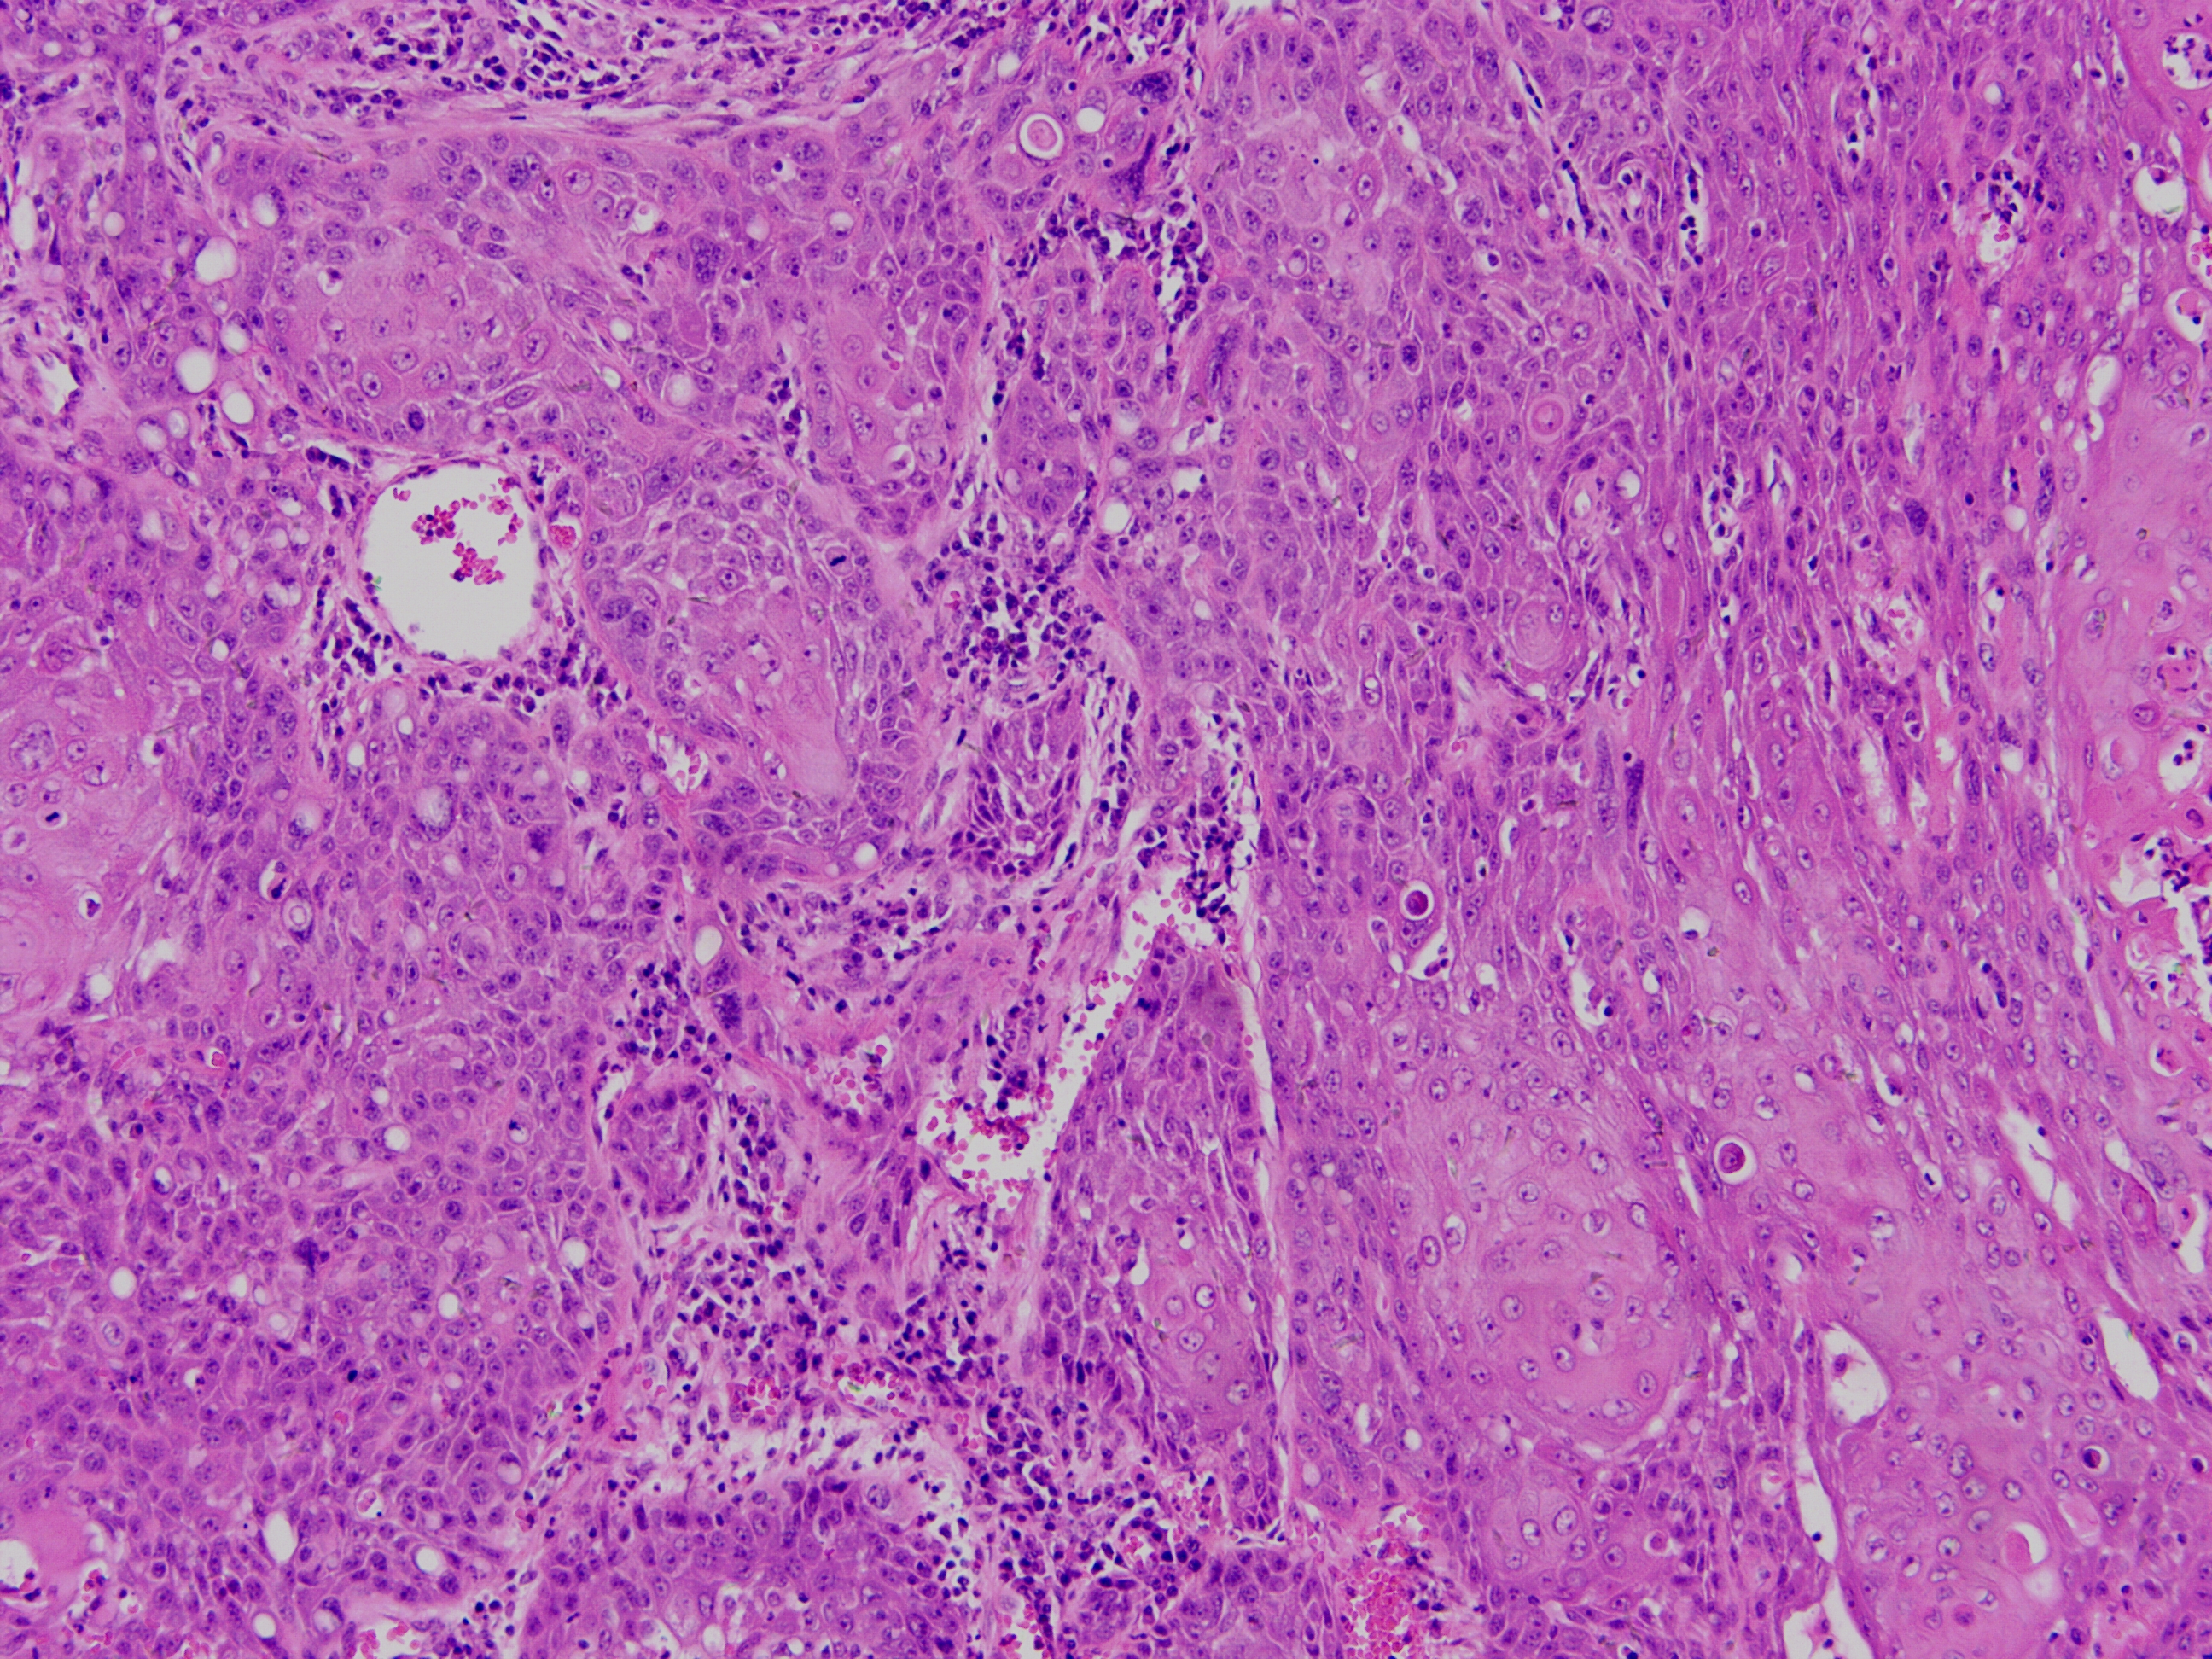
(H&E, ×100)
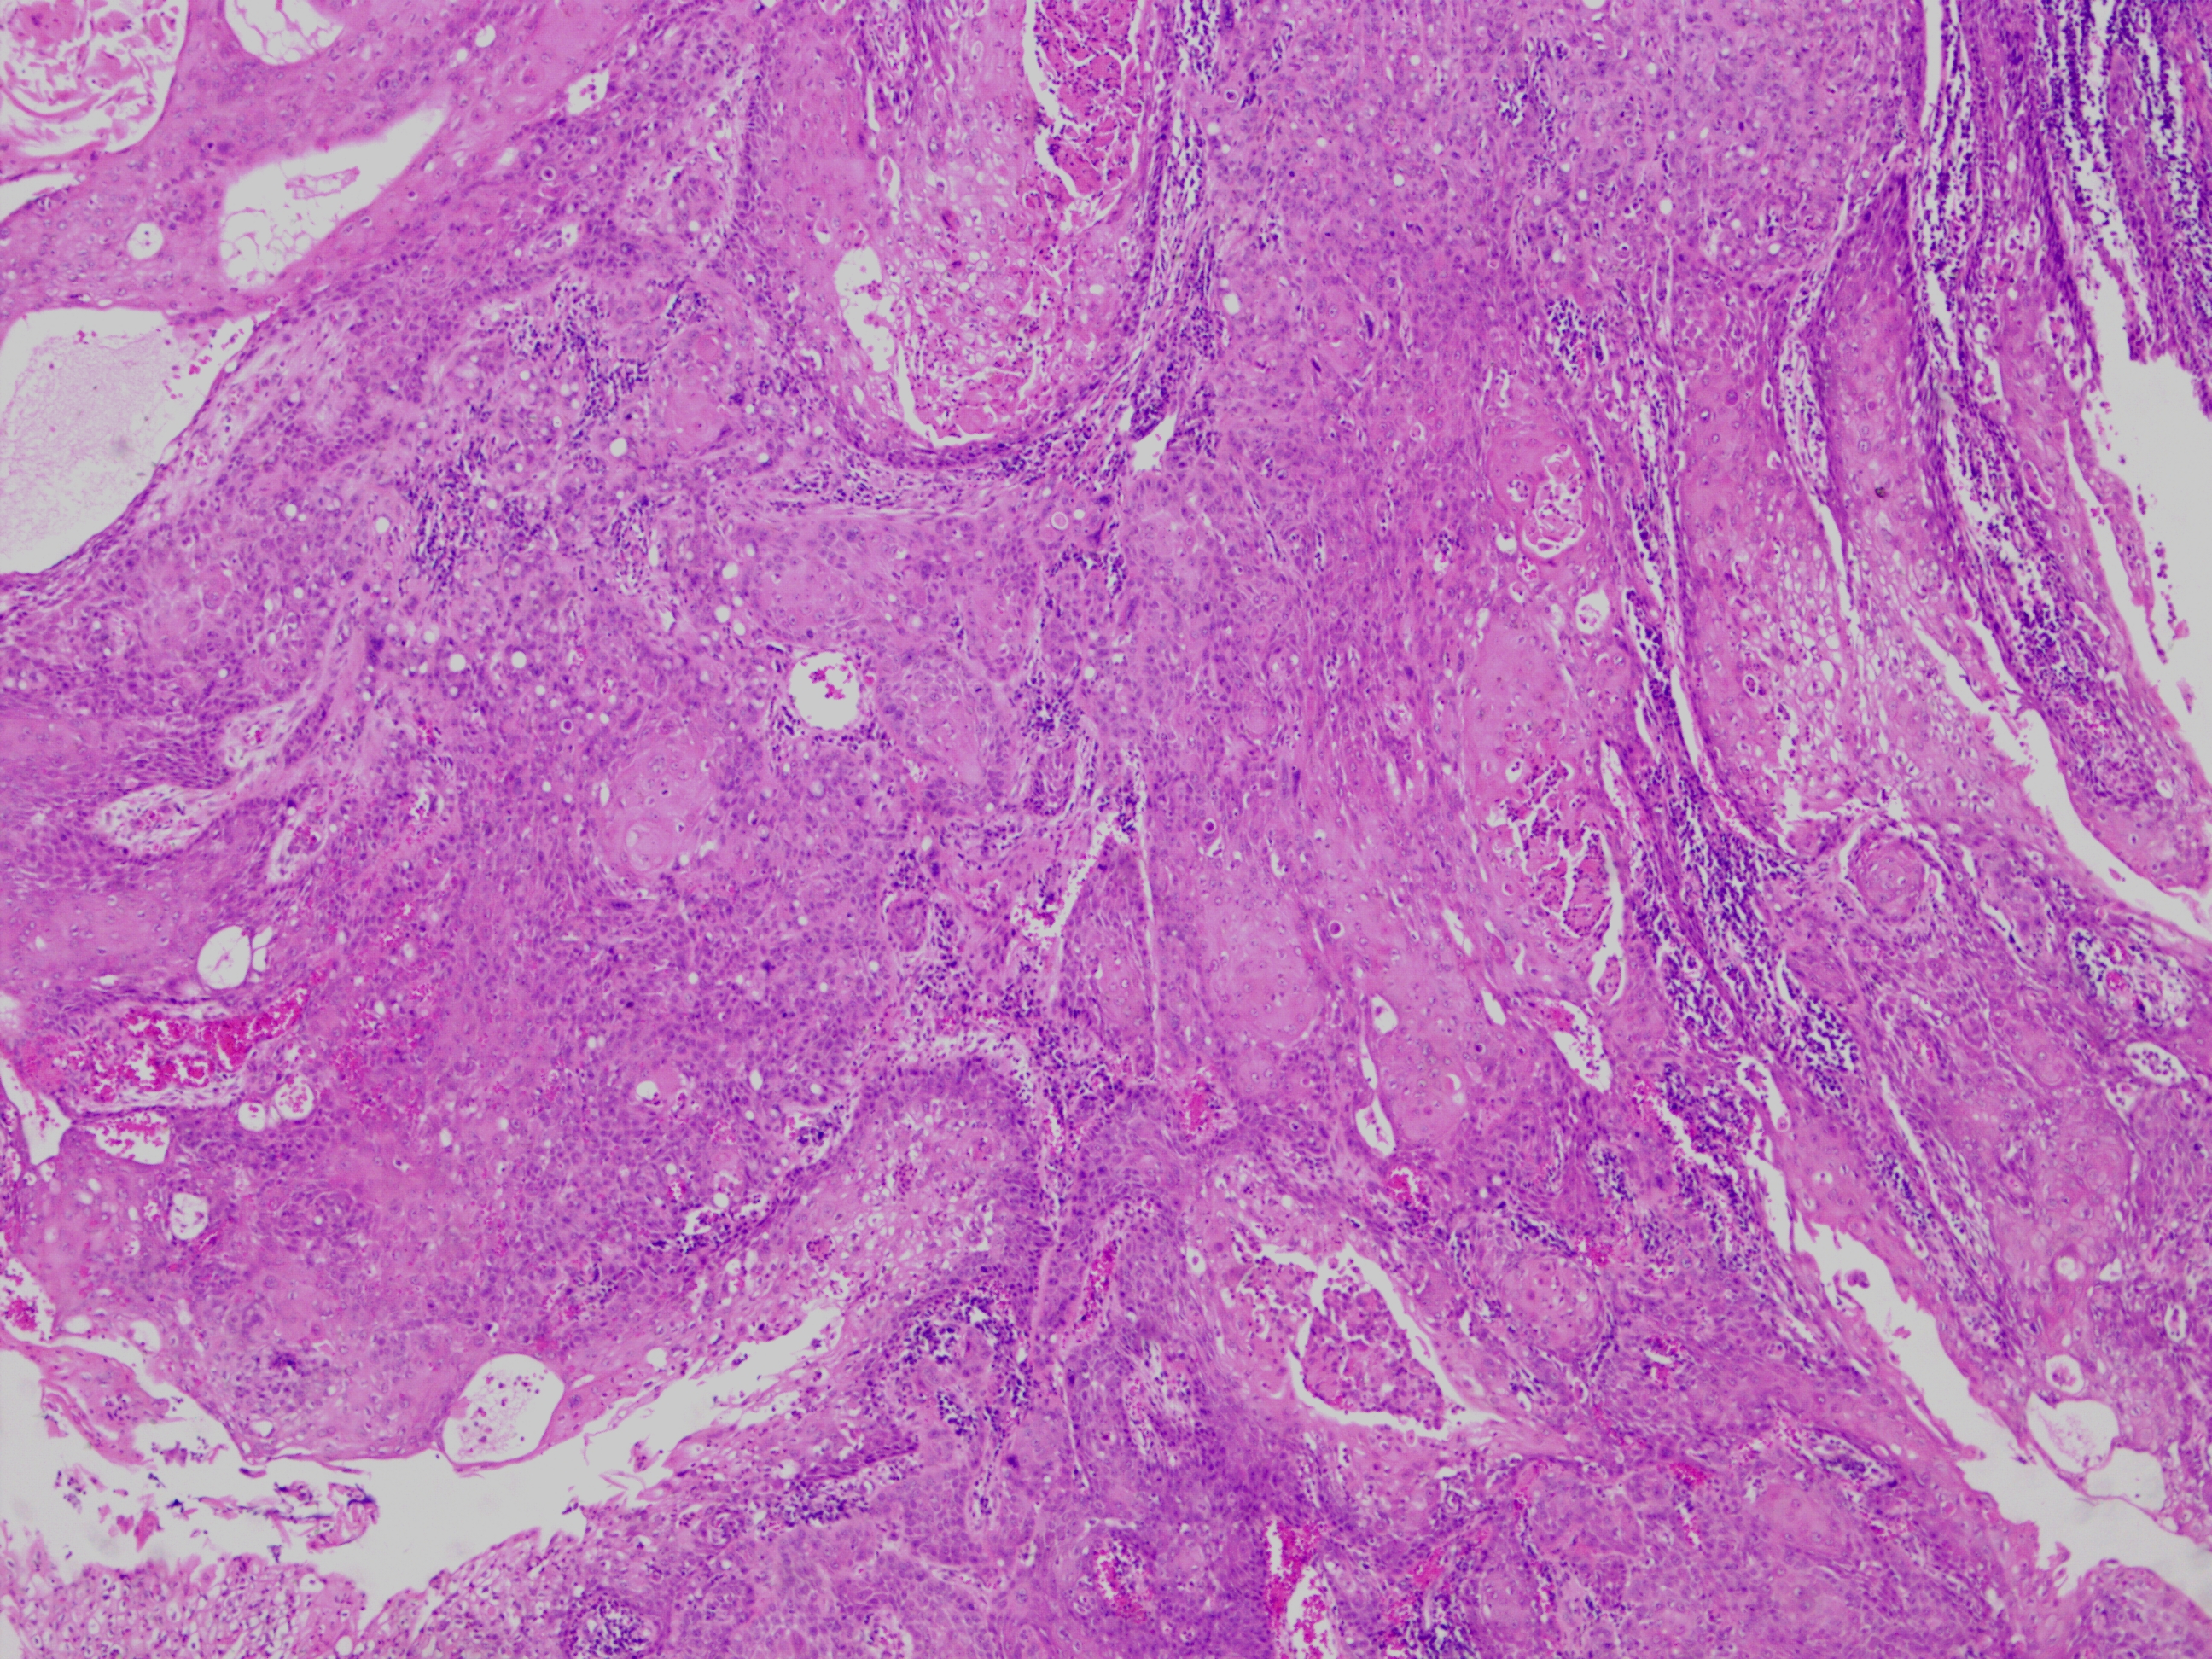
(H&E, ×40)
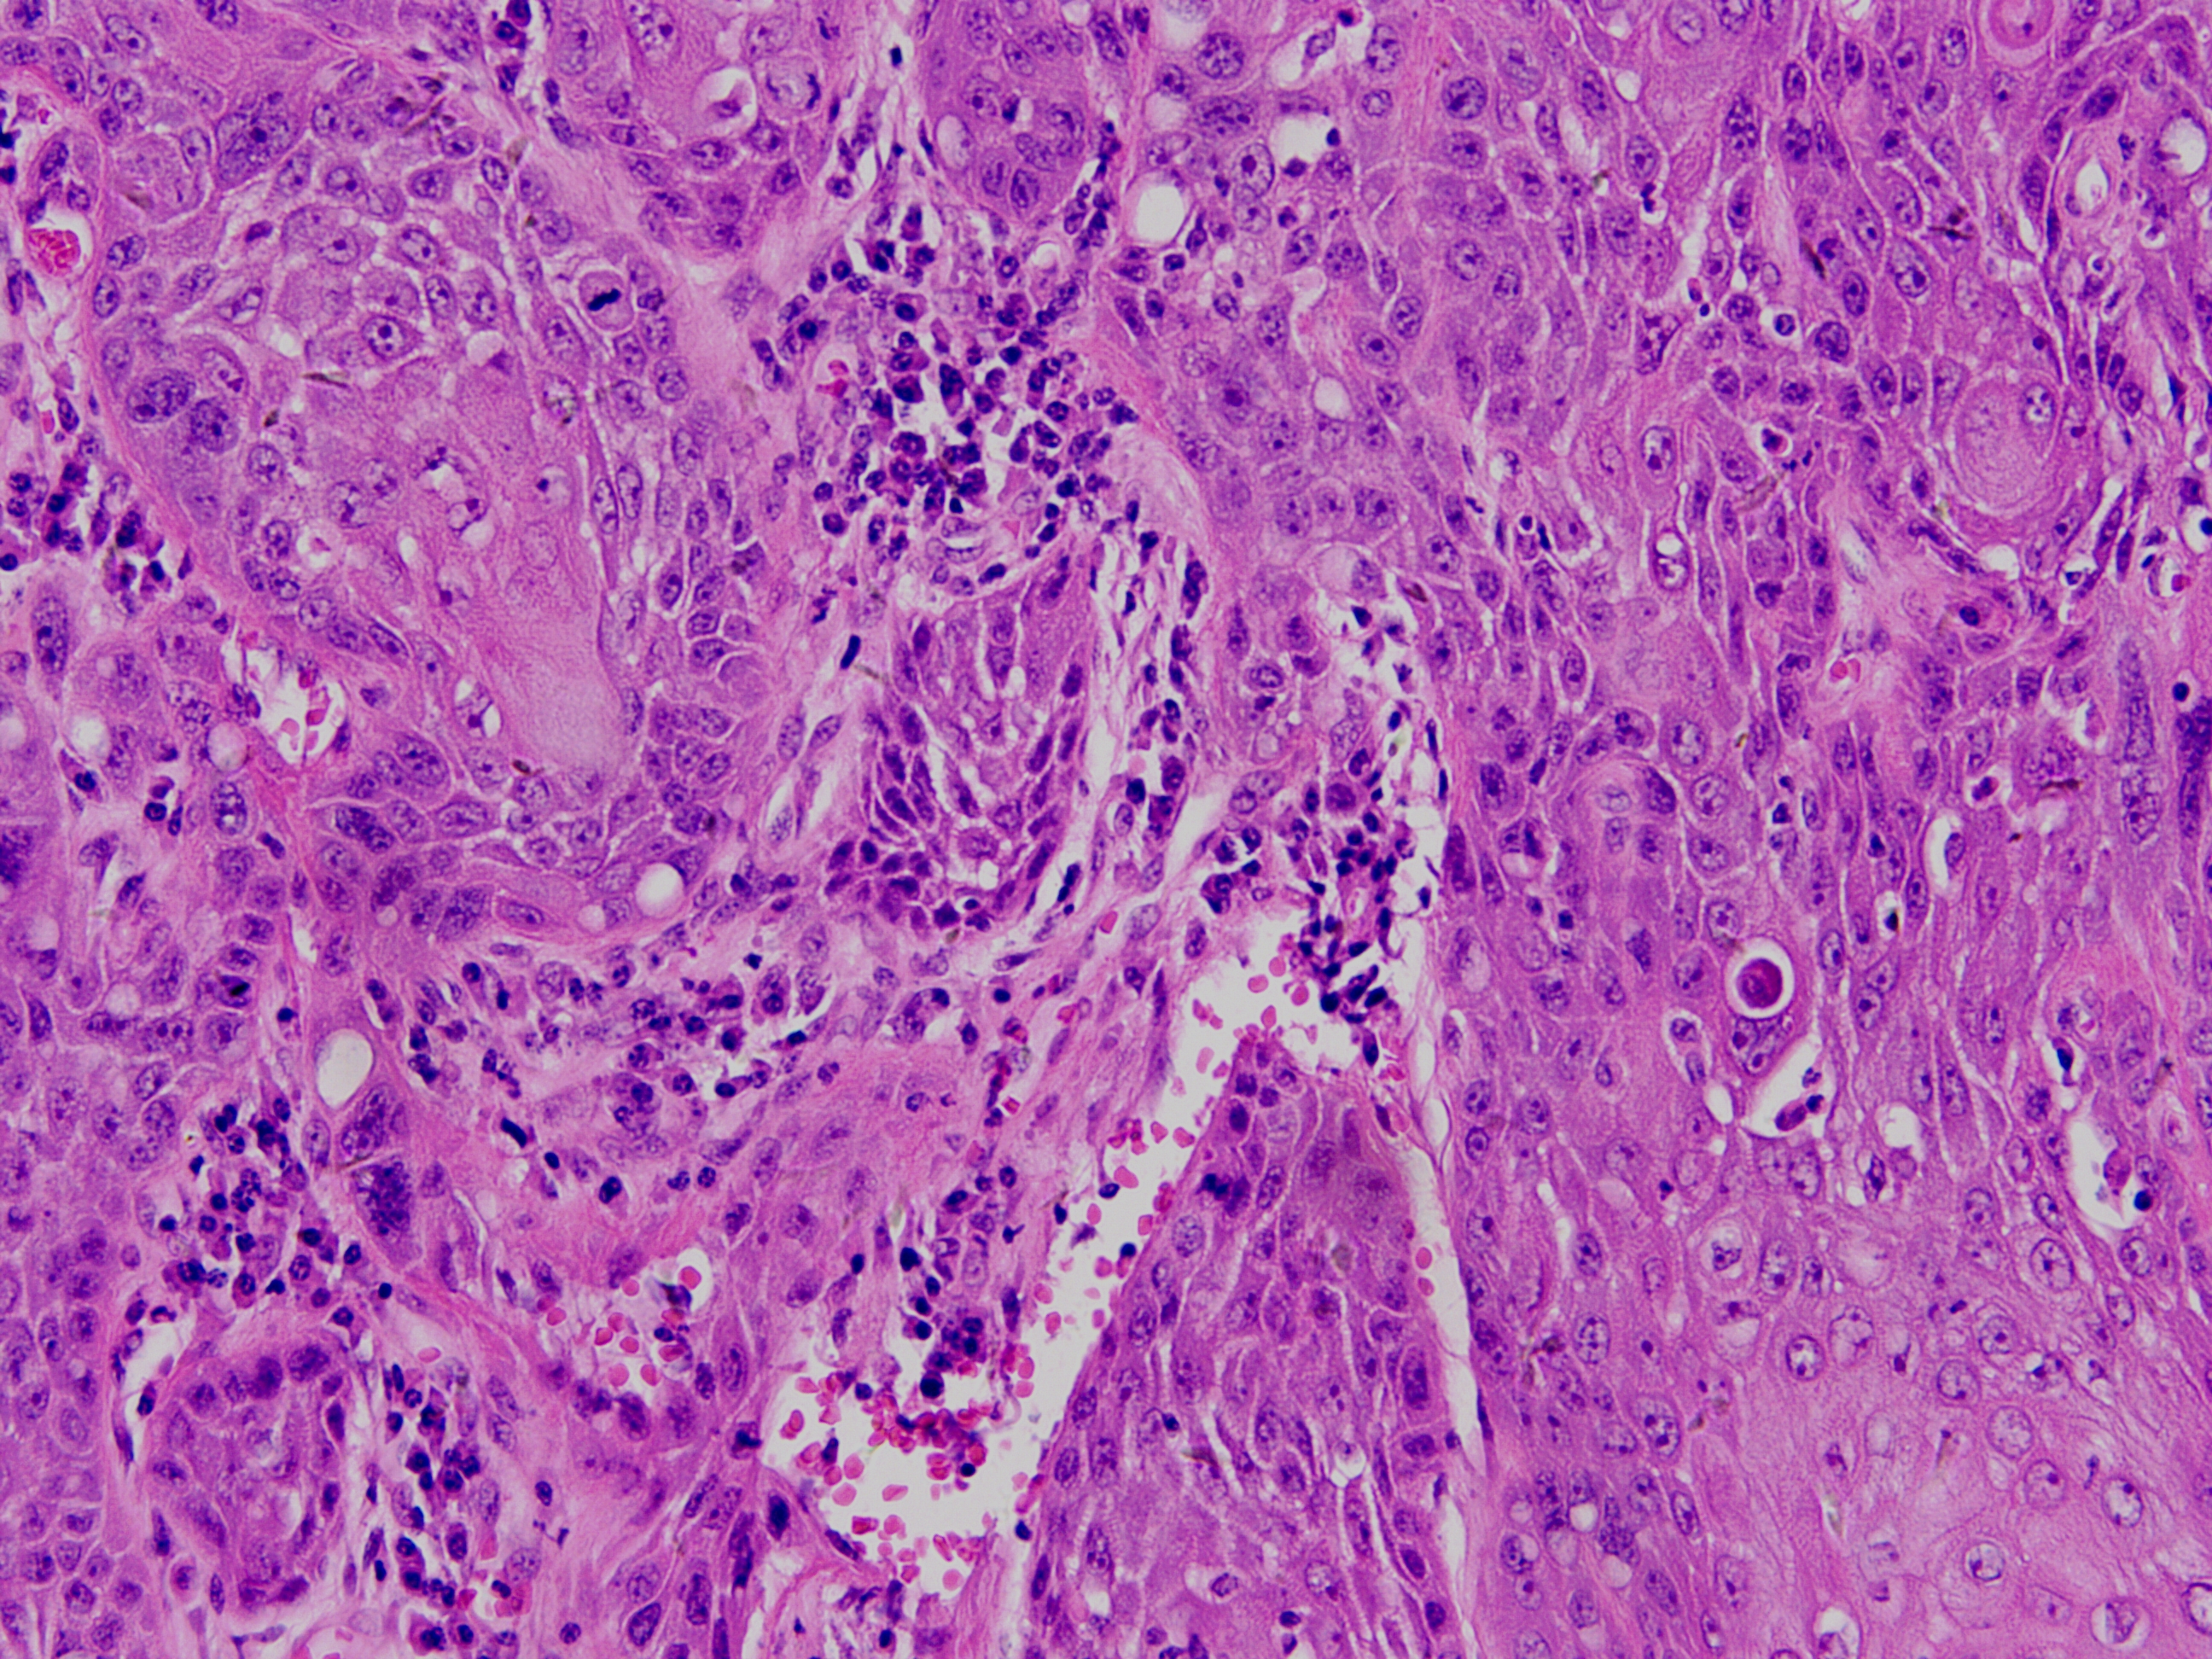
(H&E, ×200)
Light microscopy, hematoxylin and eosin stain, tissue from the gingiva or jaw. In view is the central part of the tumor.
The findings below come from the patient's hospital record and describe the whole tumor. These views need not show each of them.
{
  "diagnosis": "squamous cell carcinoma",
  "differentiation": "moderately differentiated",
  "recorded_in_chart": {
    "perineural_invasion": false,
    "vascular_invasion": false,
    "lymph_node_metastasis": true,
    "surgical_margin": "clear of tumor"
  }
}